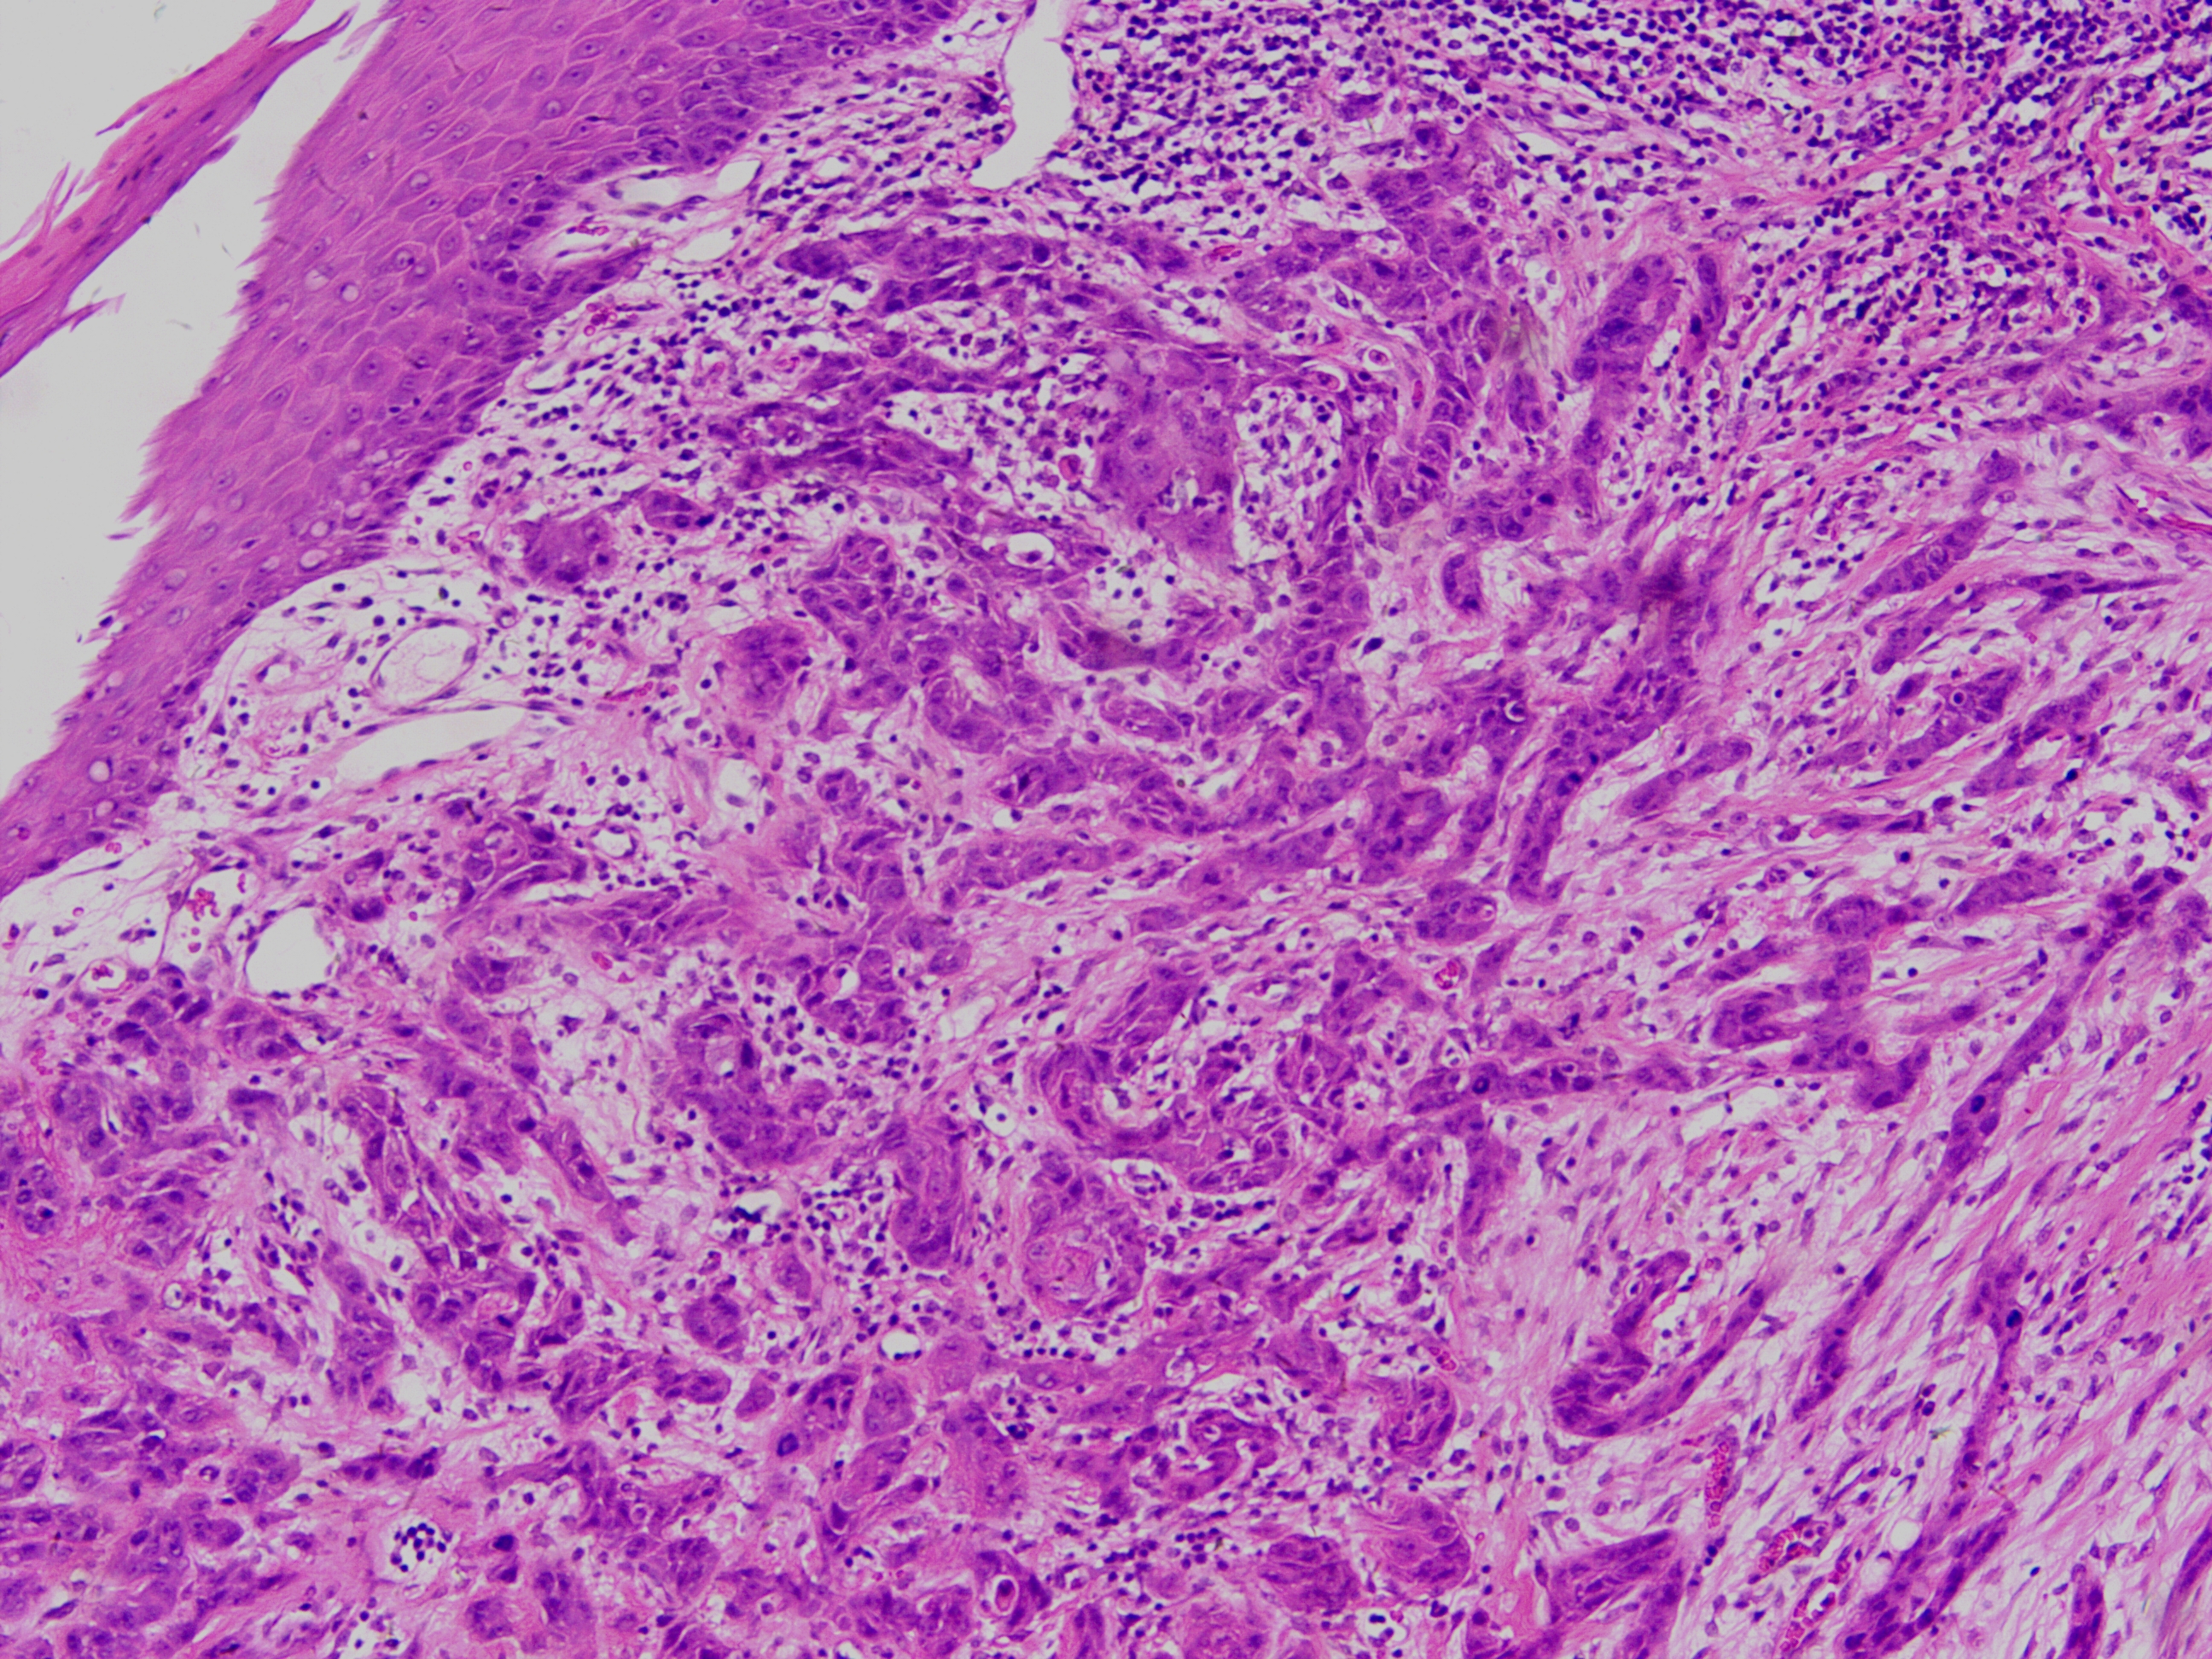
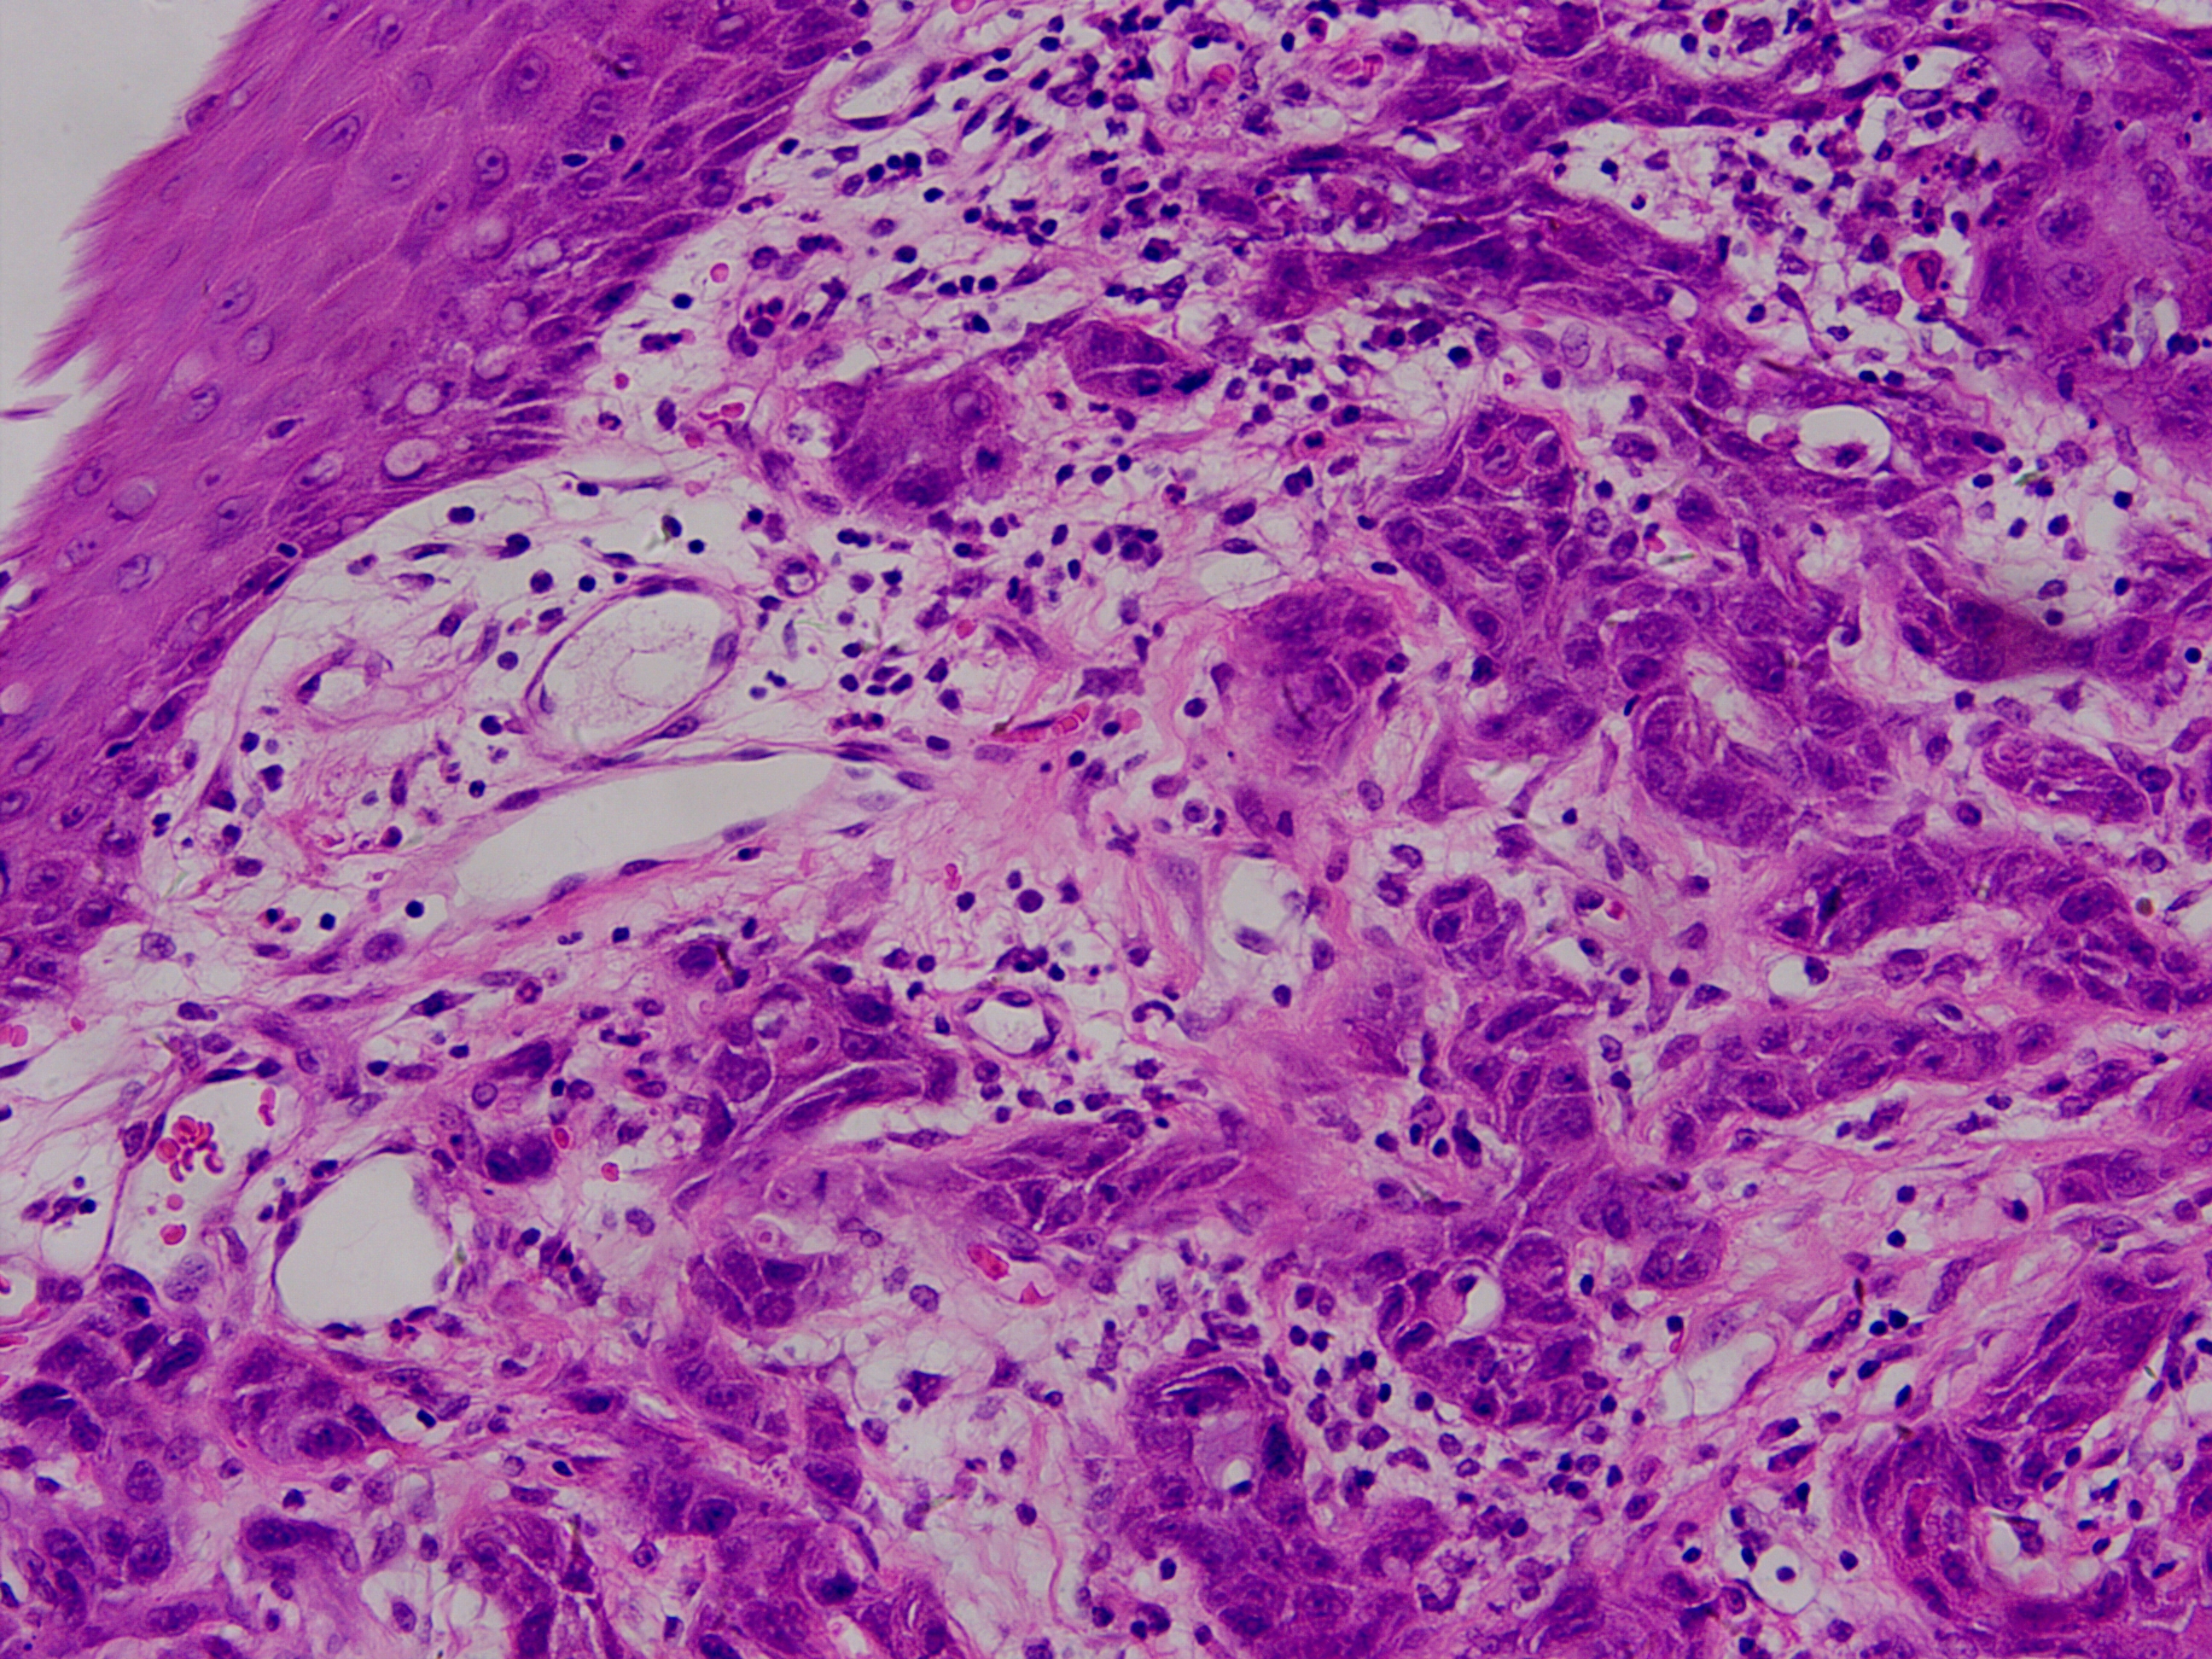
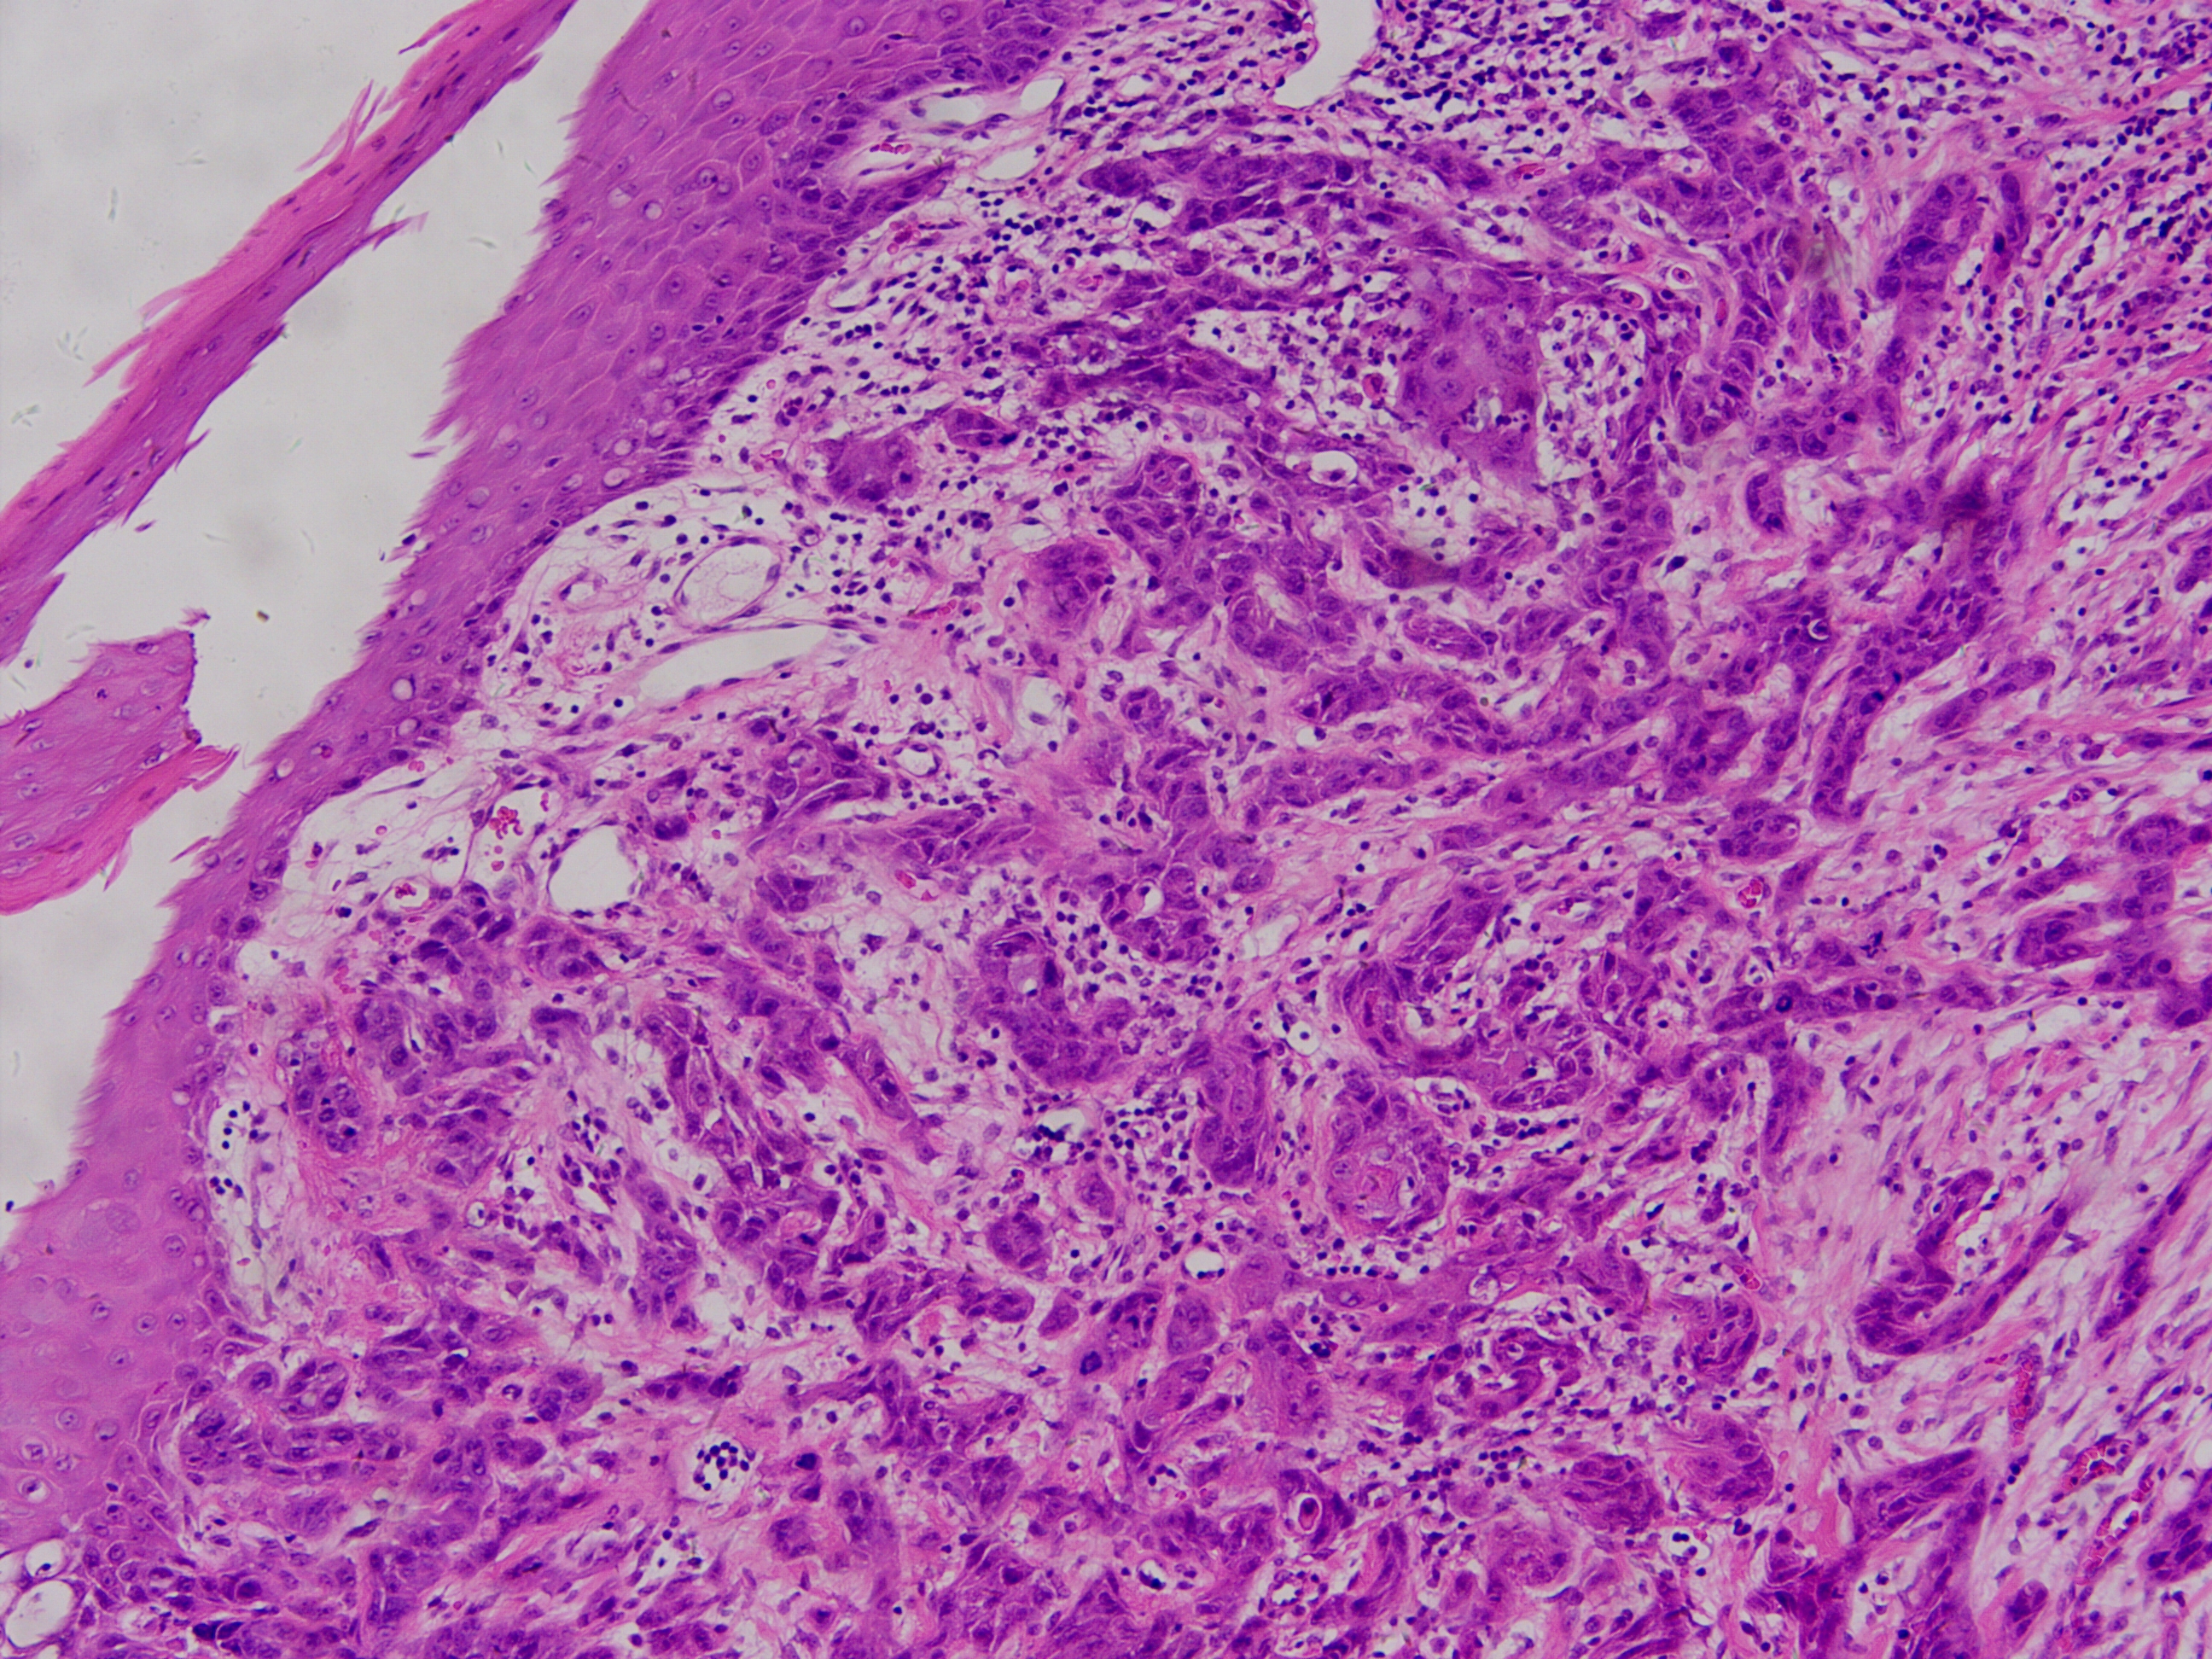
H&E section from the floor of the mouth showing the lesion.
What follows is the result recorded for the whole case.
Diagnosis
Oral squamous cell carcinoma, well differentiated.